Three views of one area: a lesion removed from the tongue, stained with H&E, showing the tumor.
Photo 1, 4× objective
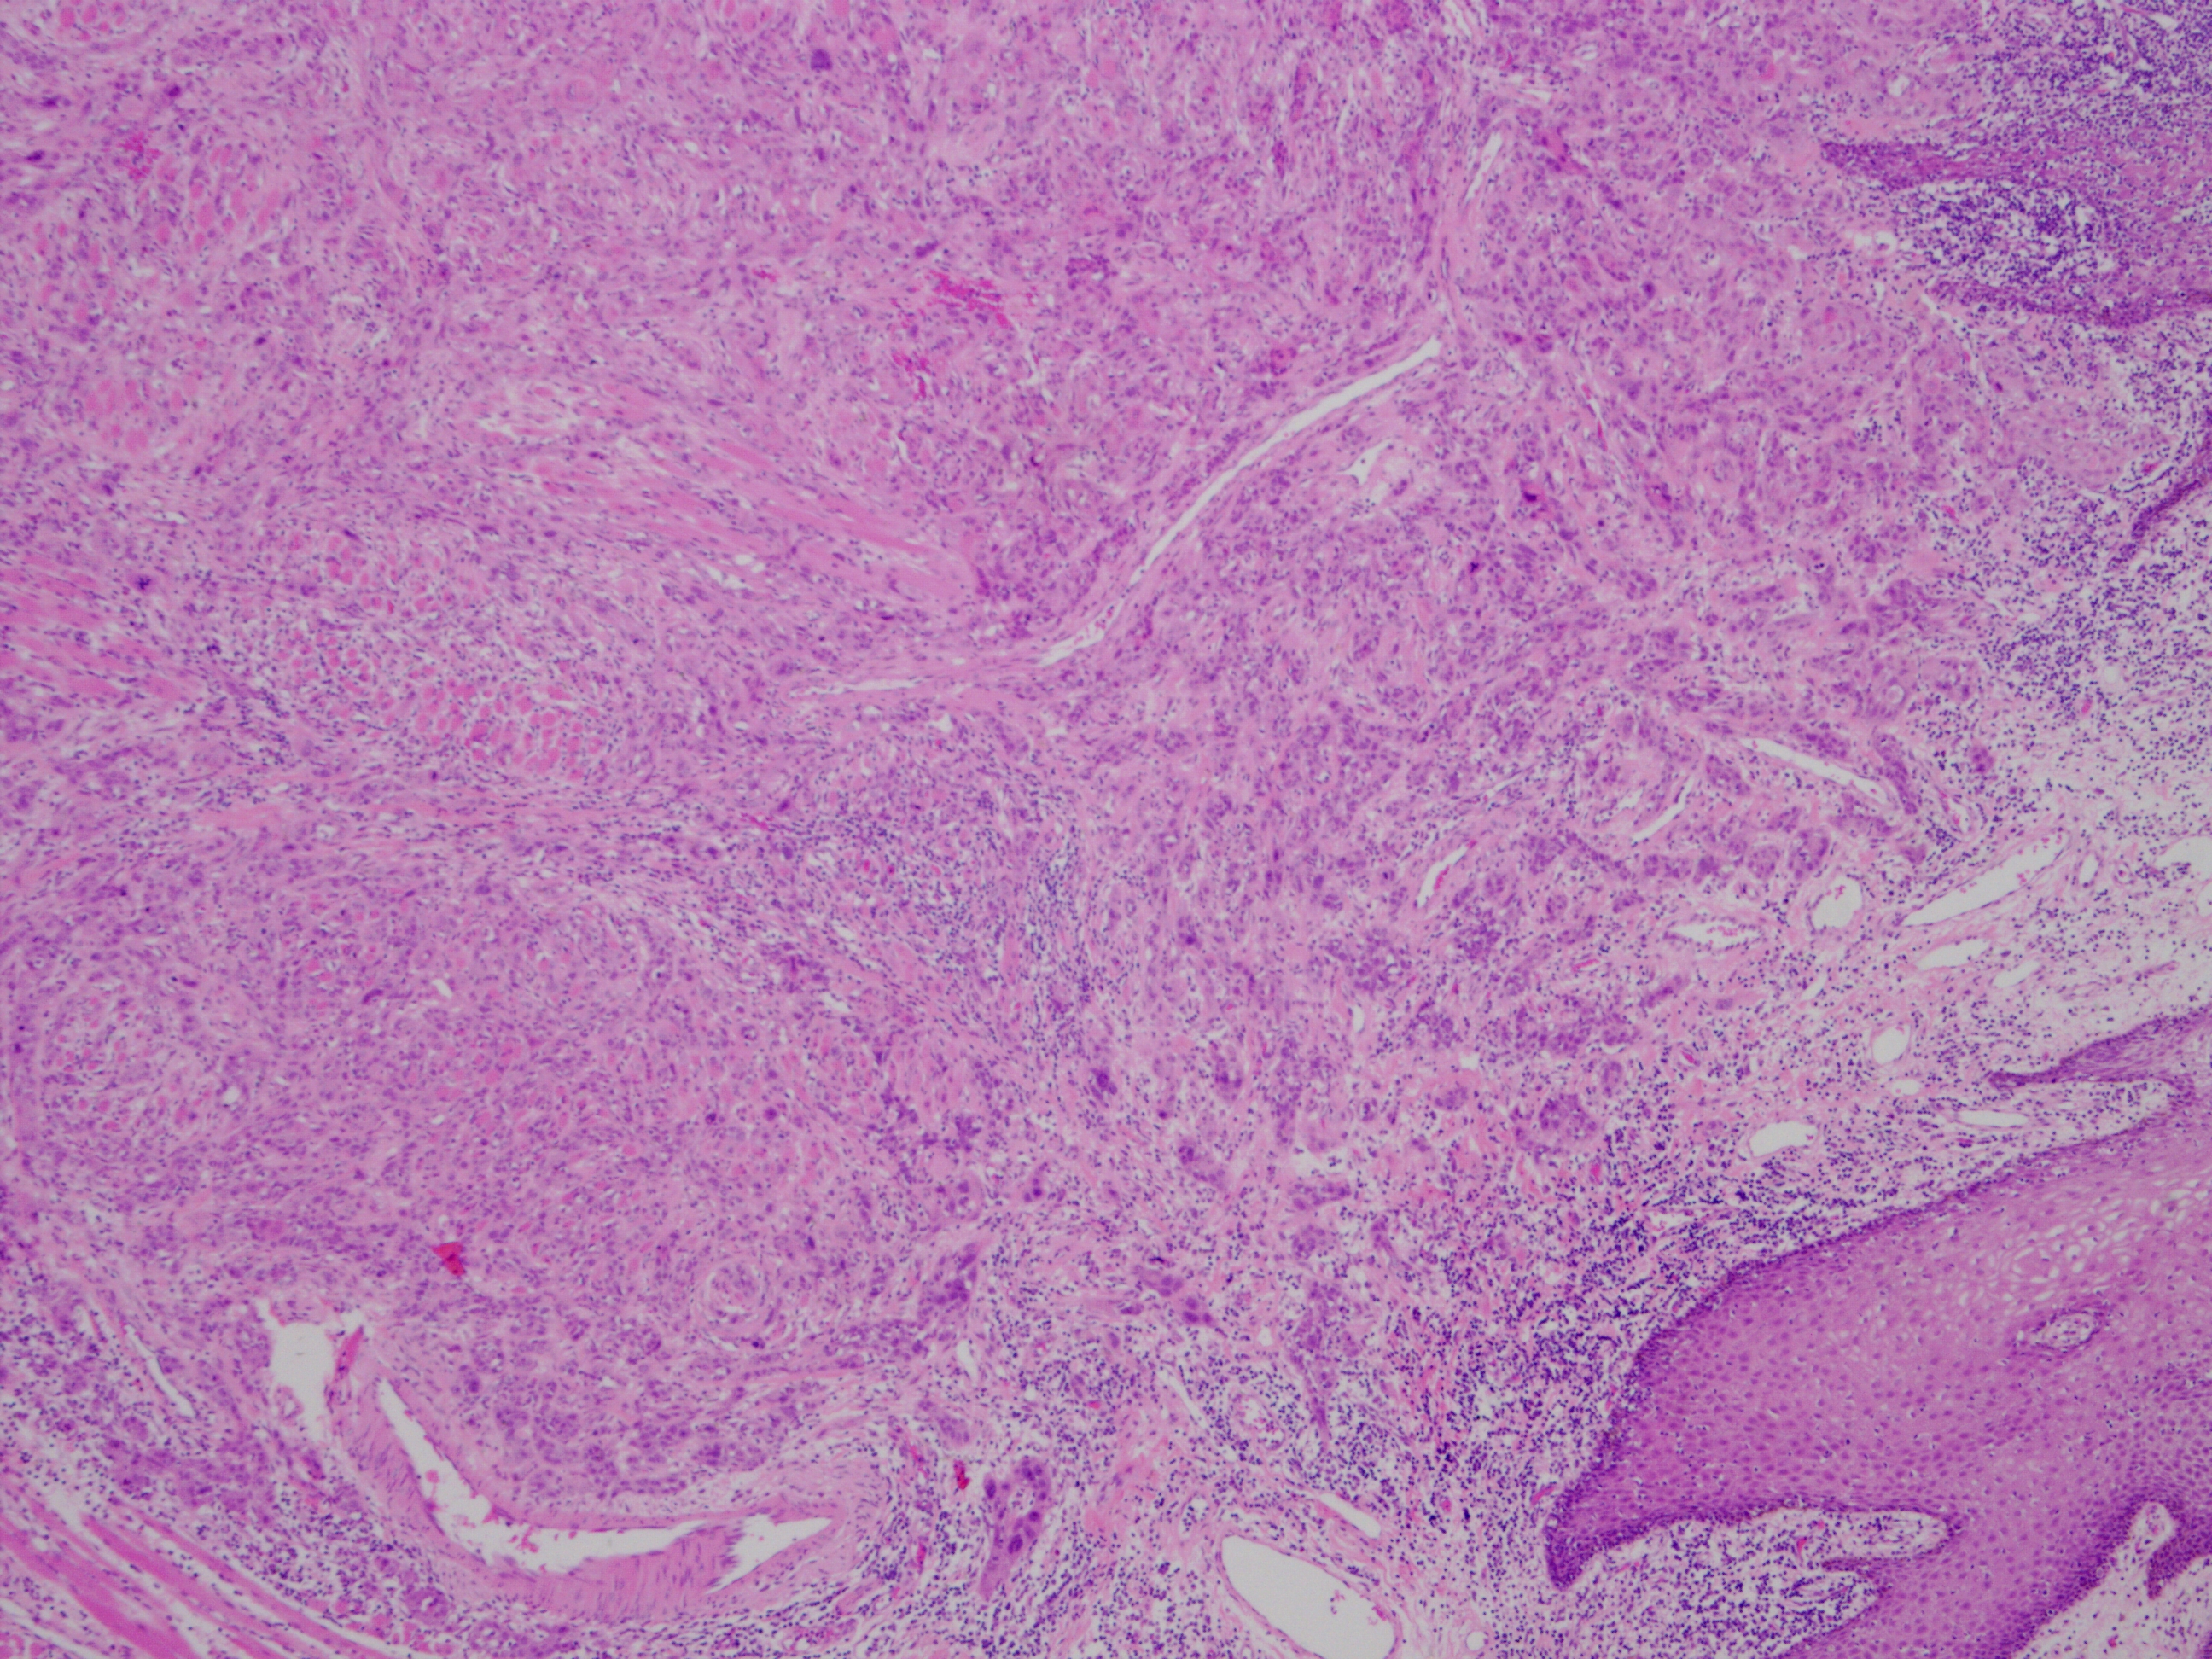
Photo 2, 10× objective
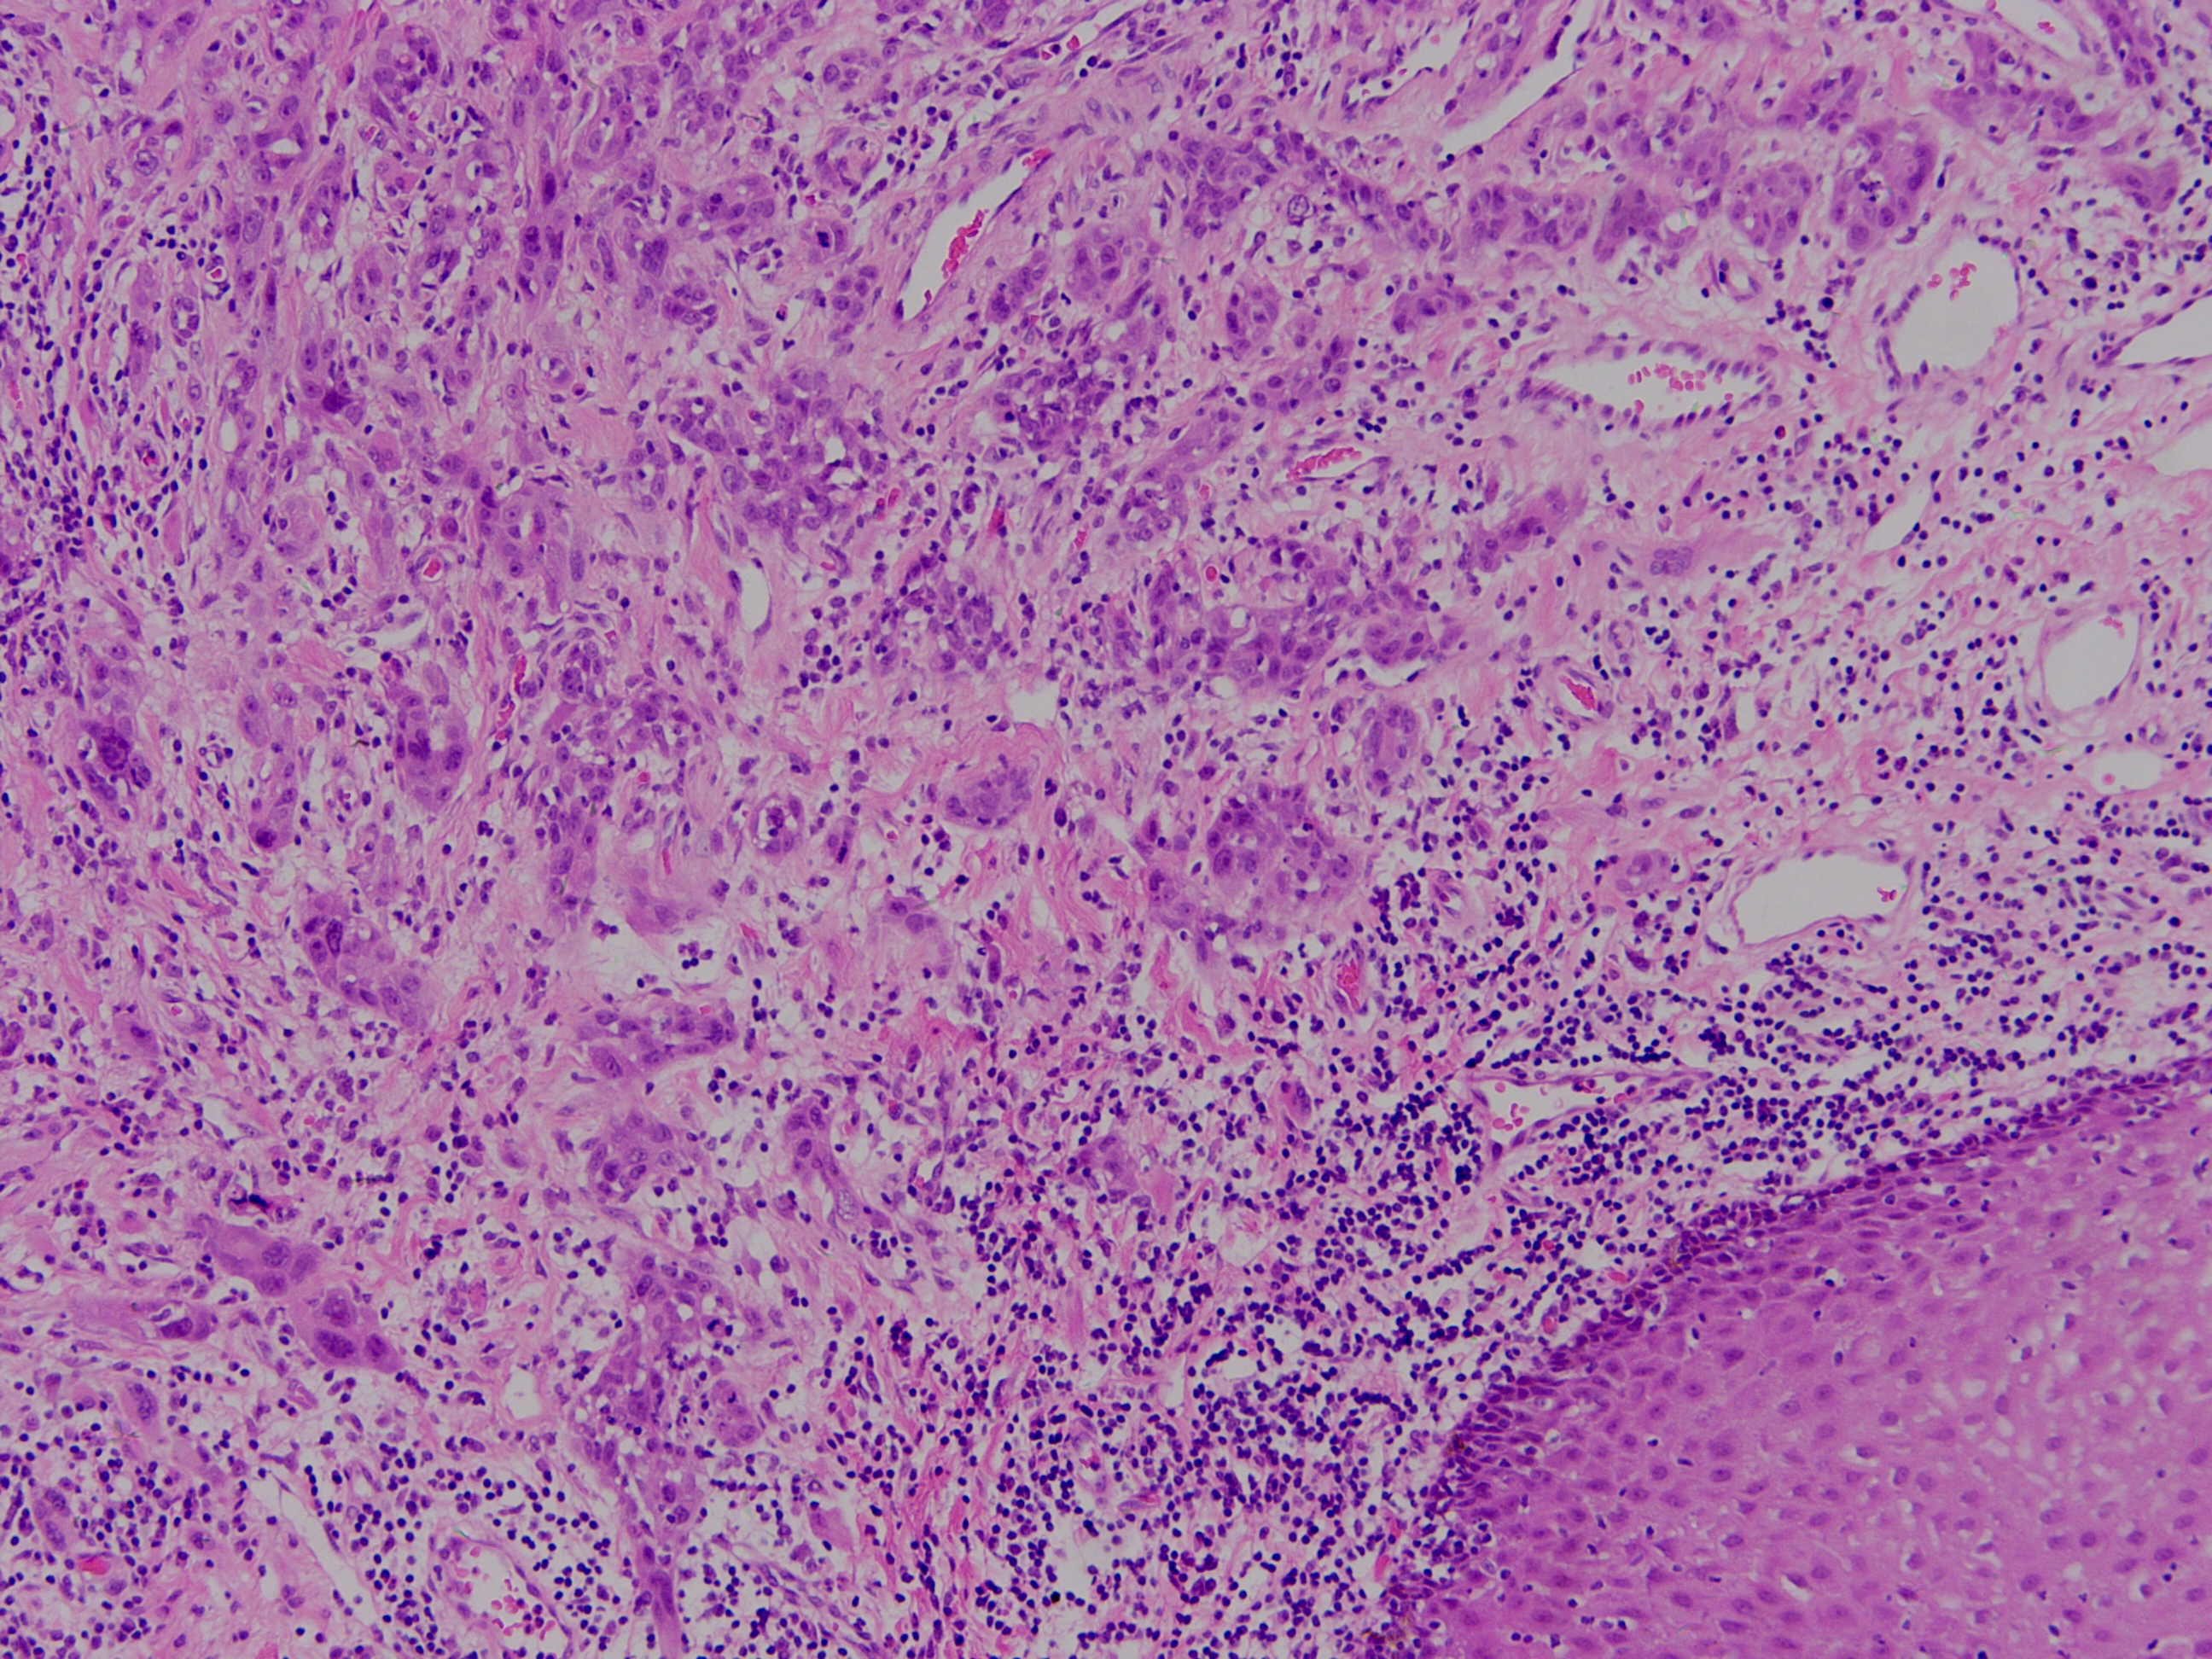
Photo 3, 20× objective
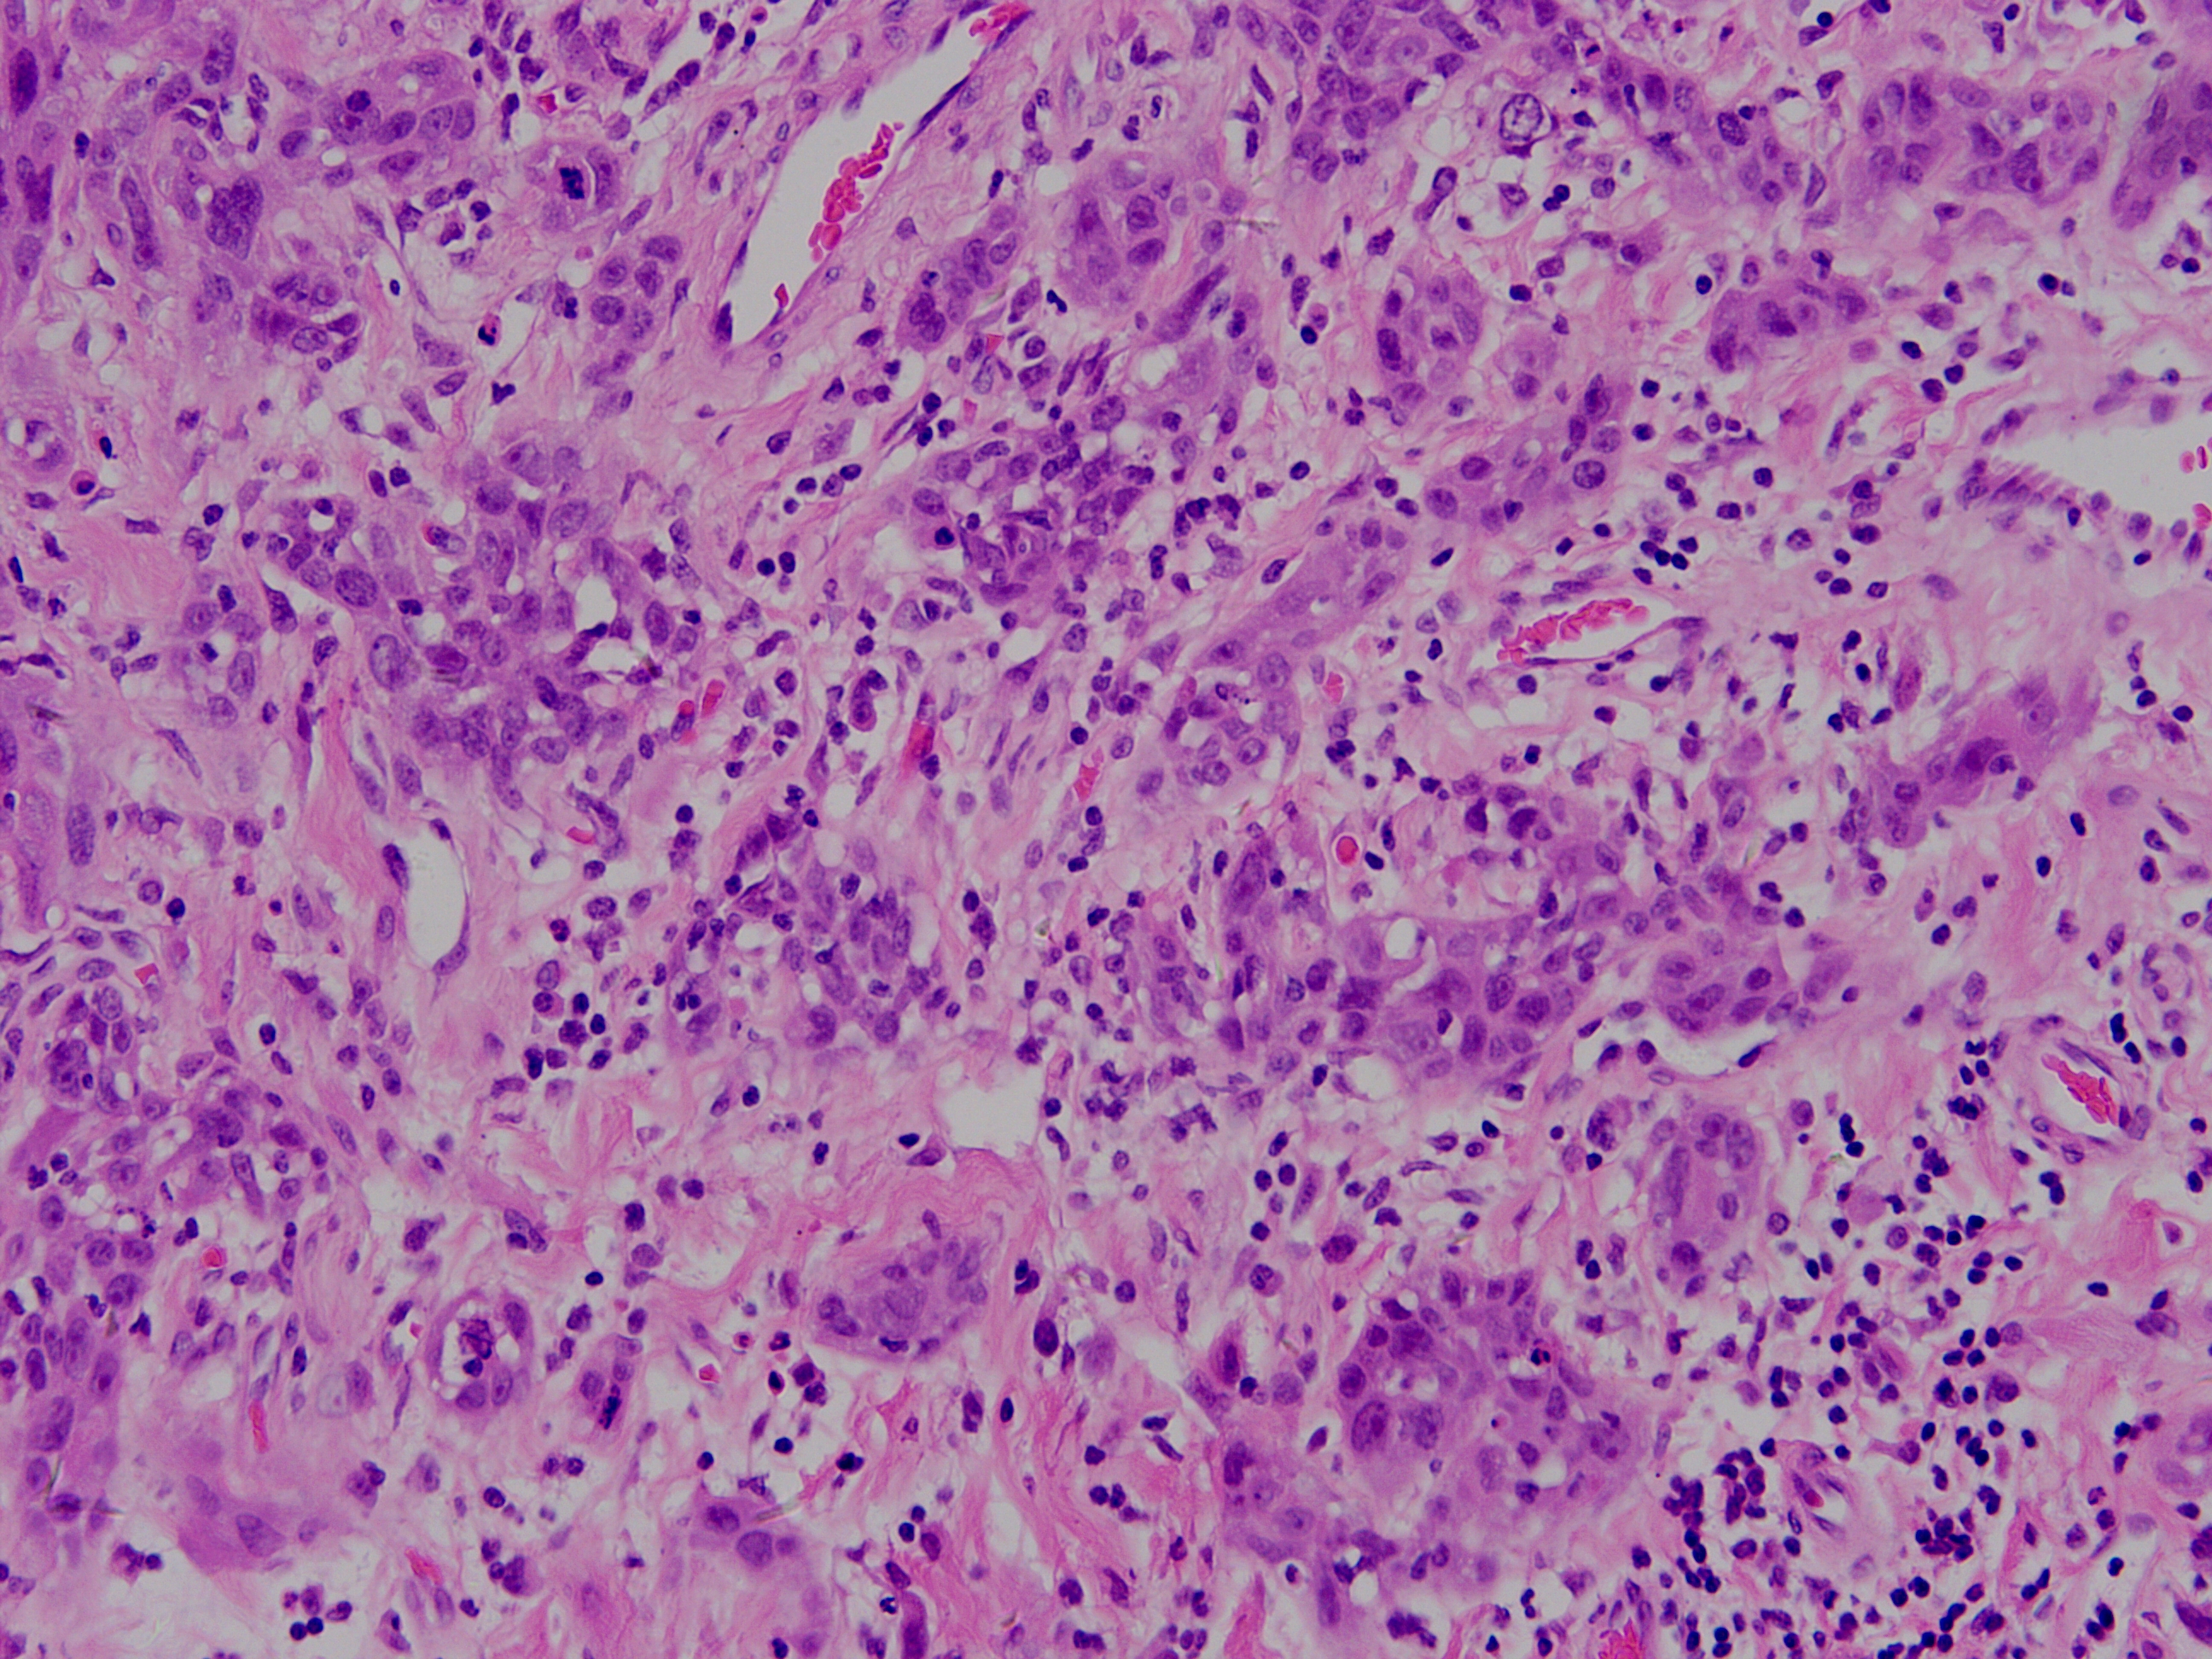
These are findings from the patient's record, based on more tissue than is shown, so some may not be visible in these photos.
The patient's tumor was reported as squamous cell carcinoma, poorly differentiated. Recorded findings include intravascular tumor emboli and regional lymph node metastasis. No evidence of perineural invasion is recorded. The record gives the resection margin as negative.